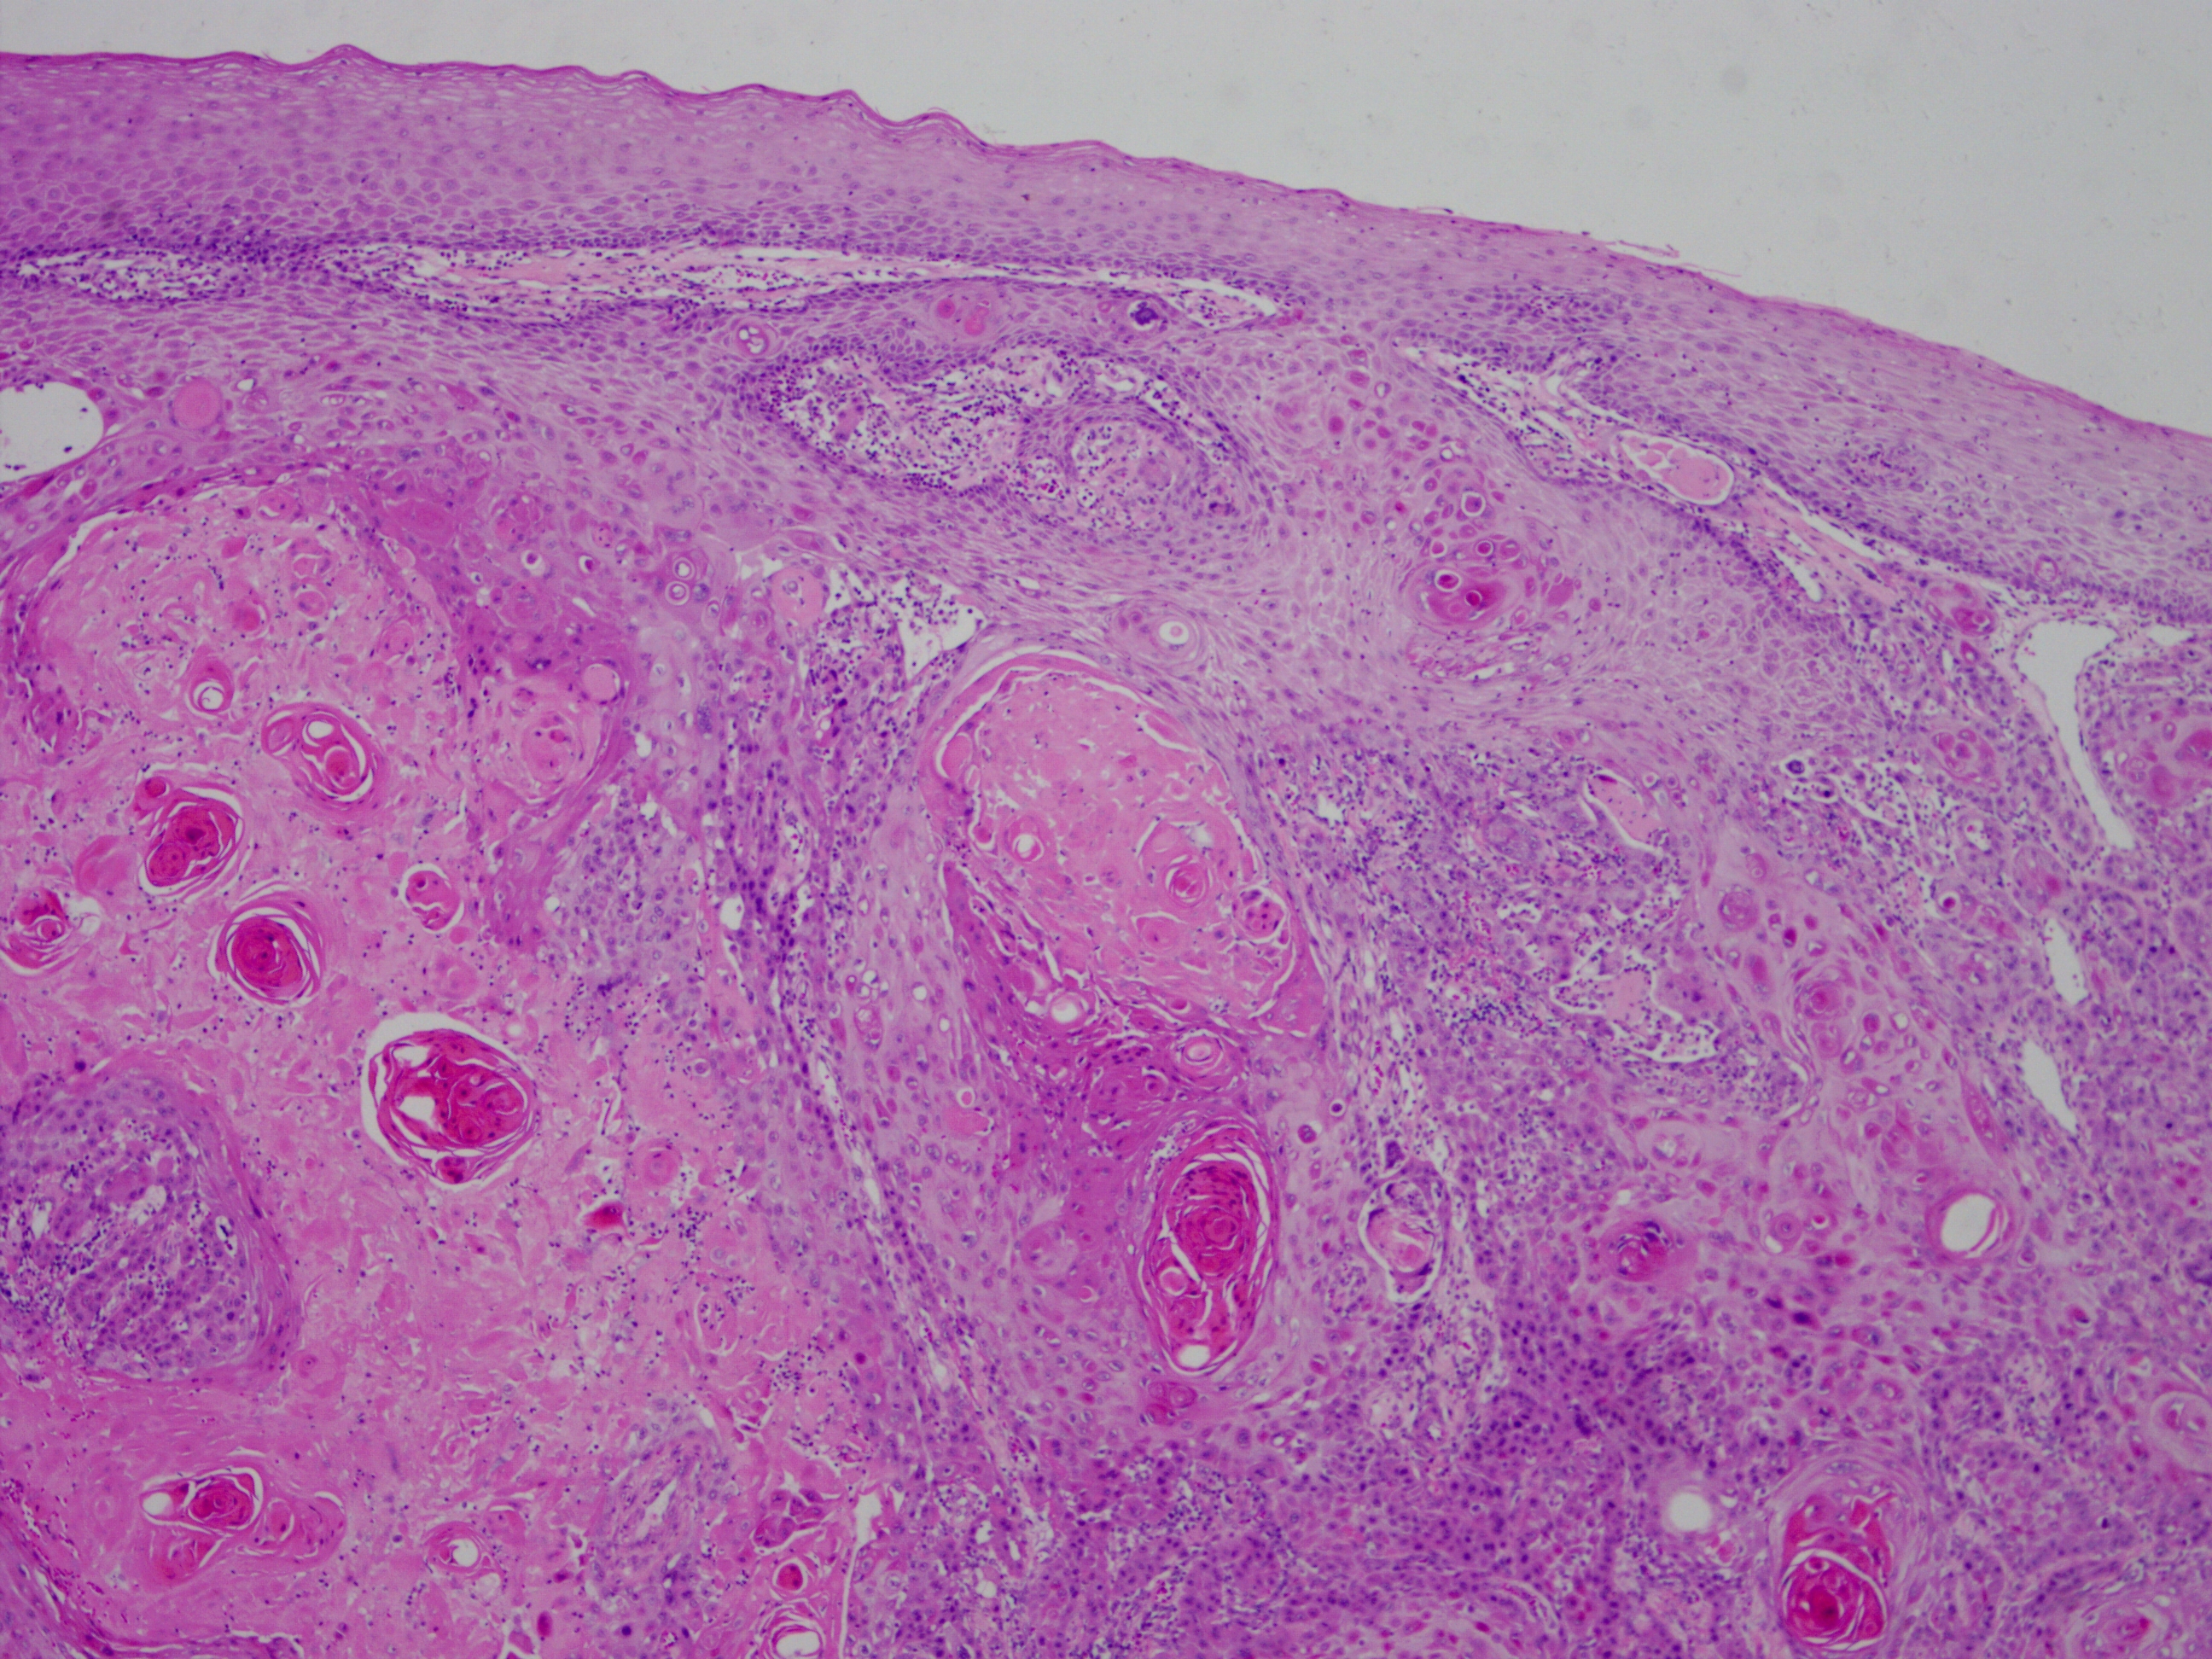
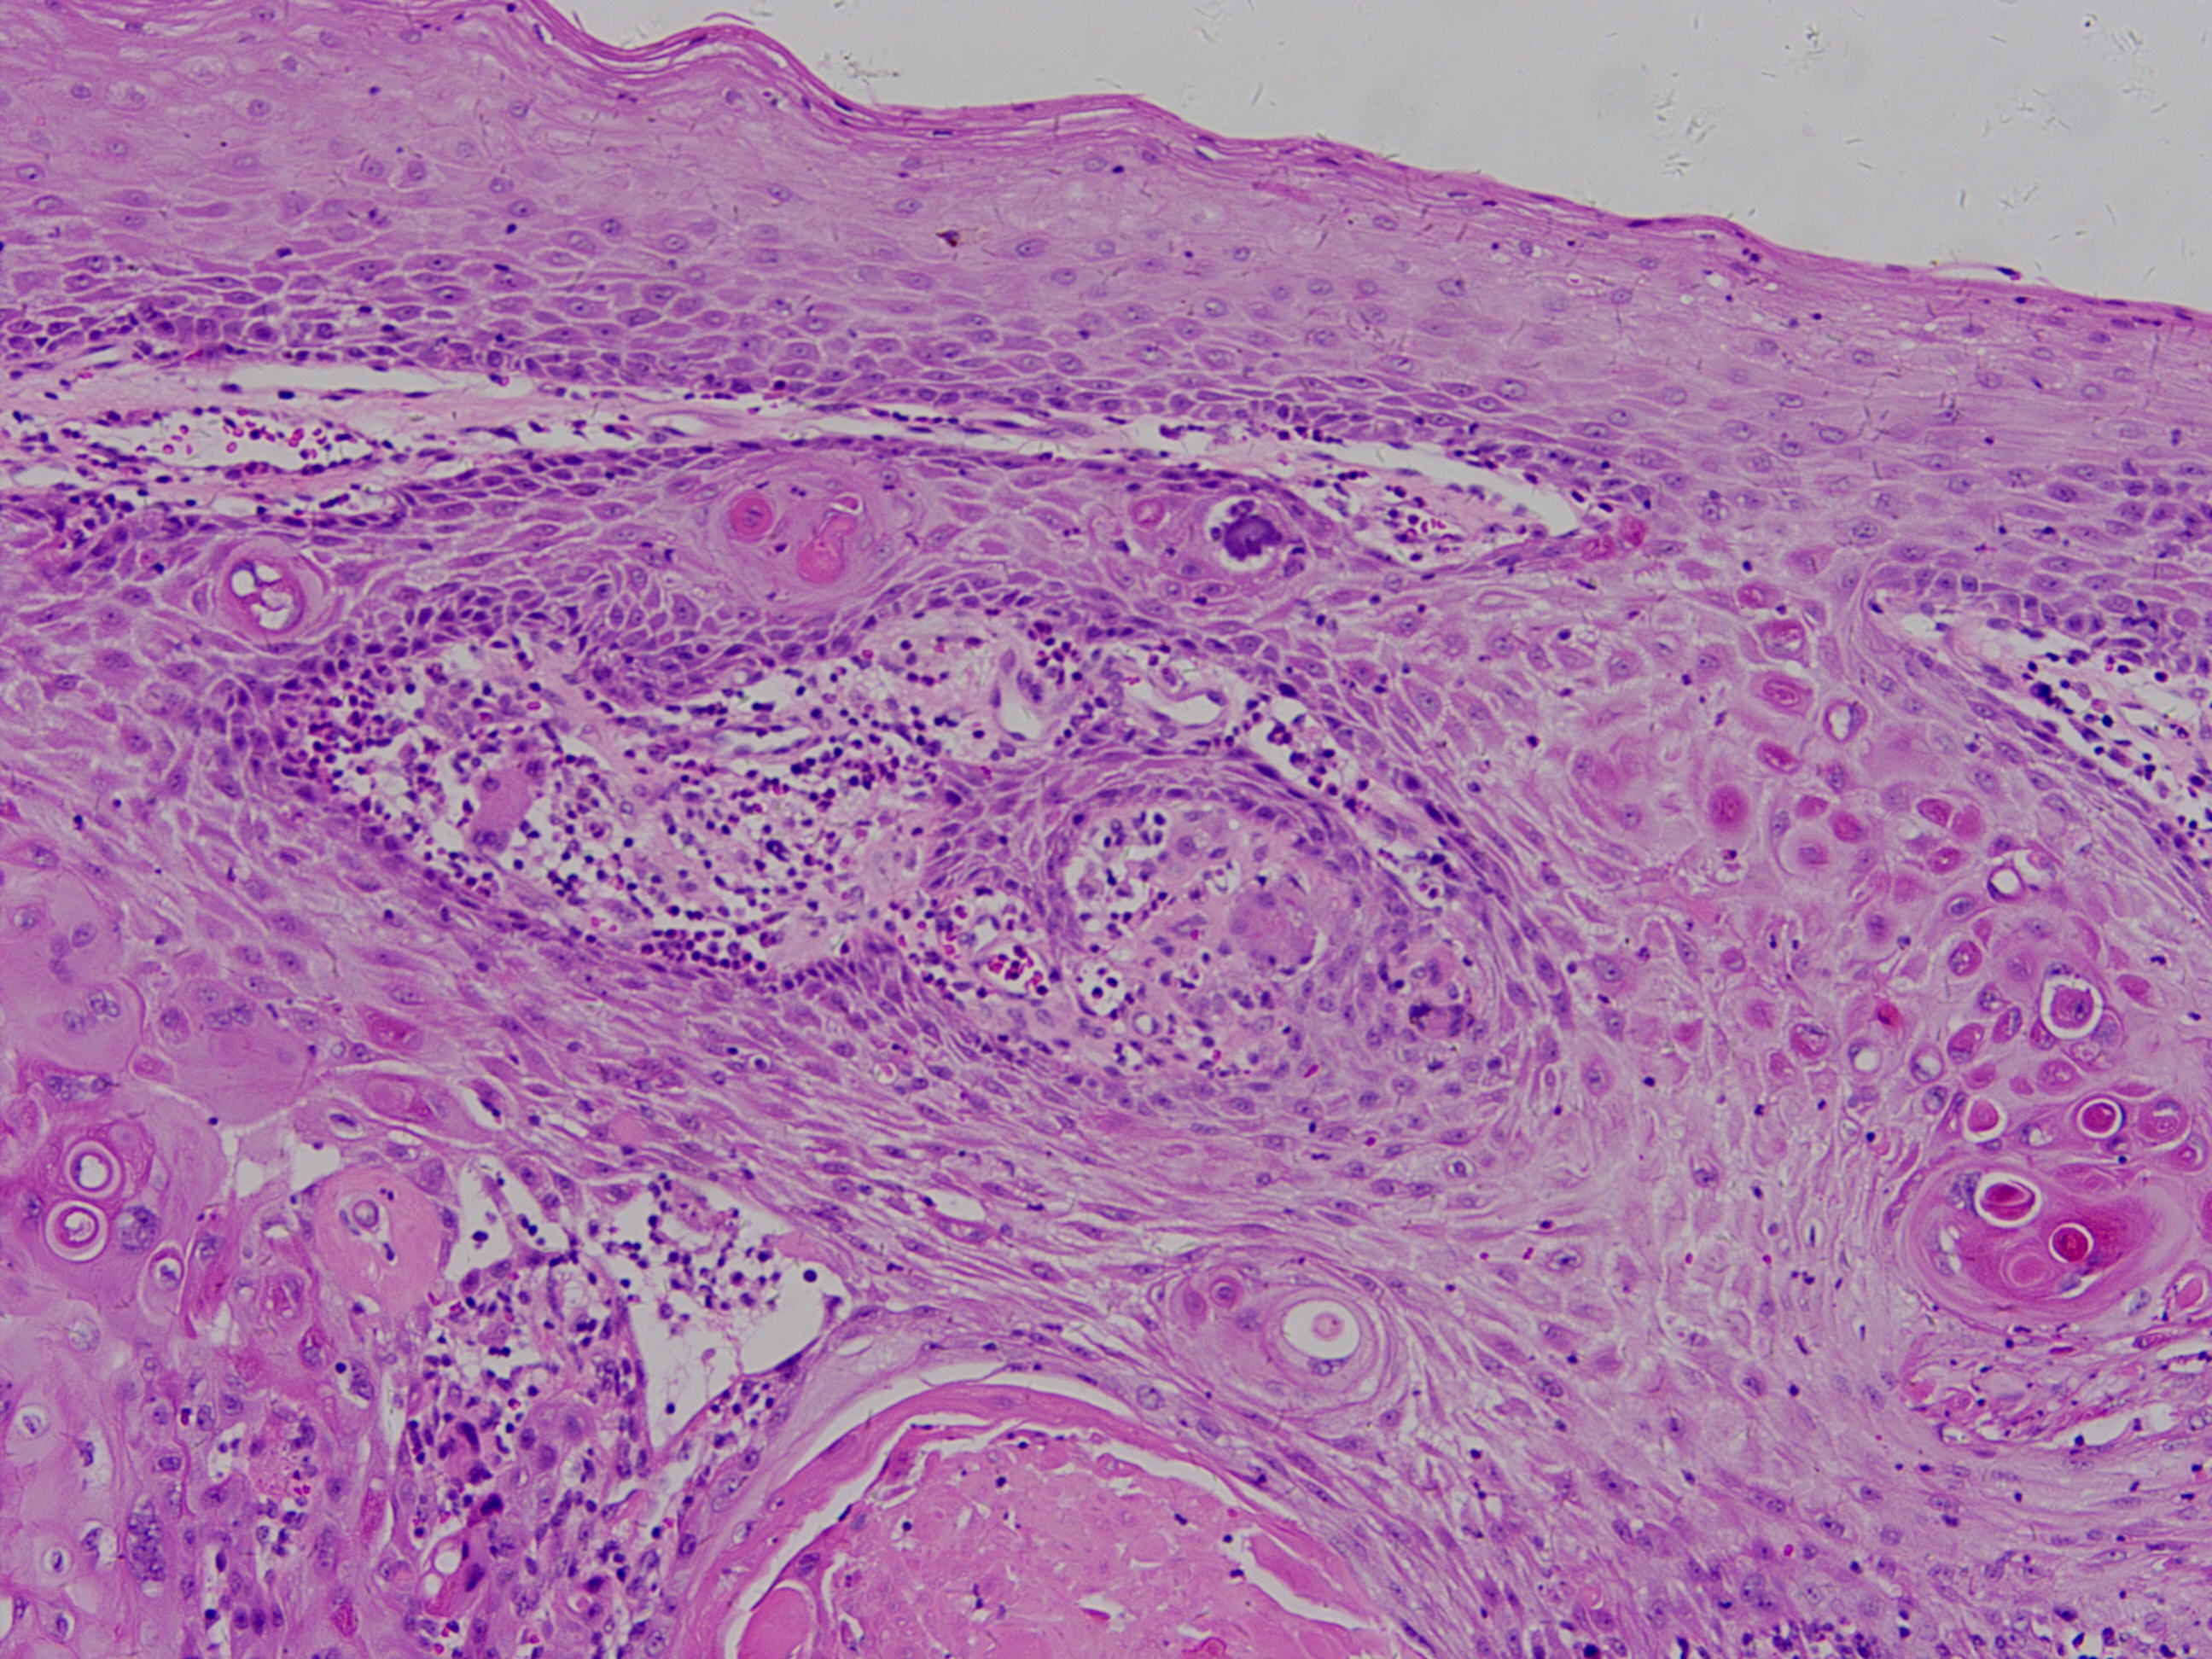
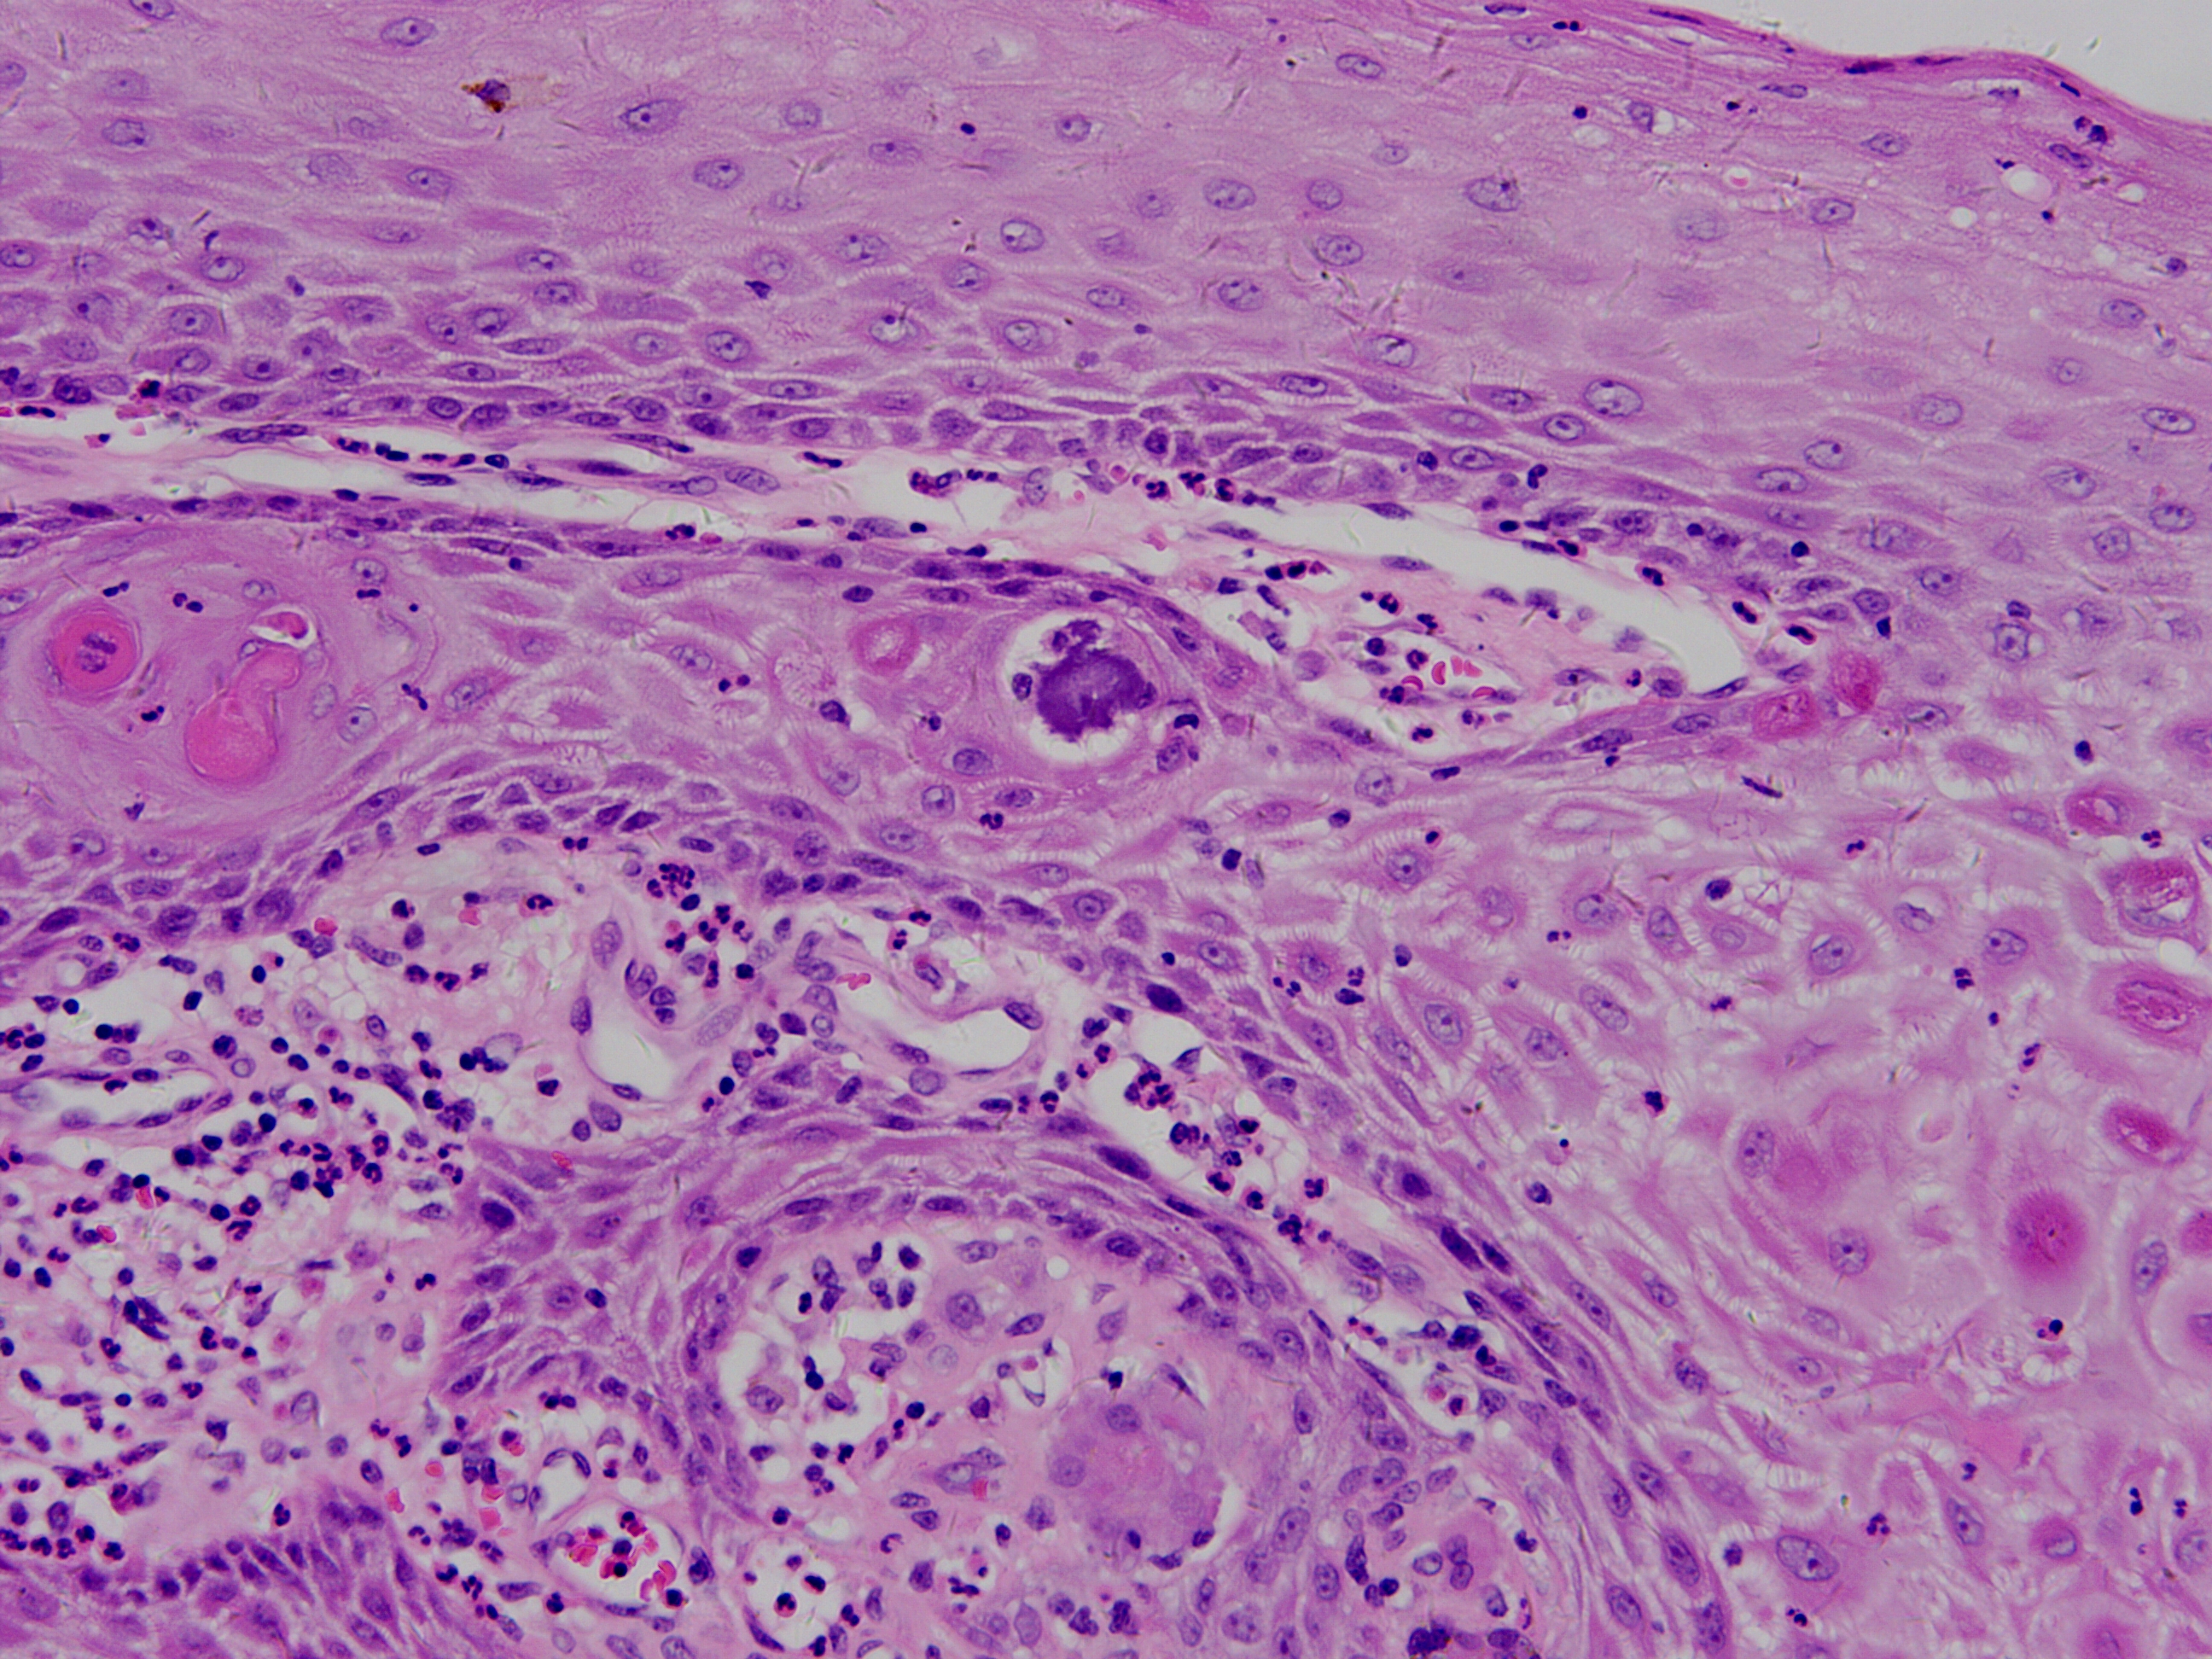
H&E-stained tissue from a patient who had surgery for a lesion of the tongue. The photos show the lesion at total magnifications of 40×, 100× and 200×, in that order.
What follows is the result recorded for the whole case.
Diagnosis: squamous cell carcinoma
Differentiation: moderately differentiated